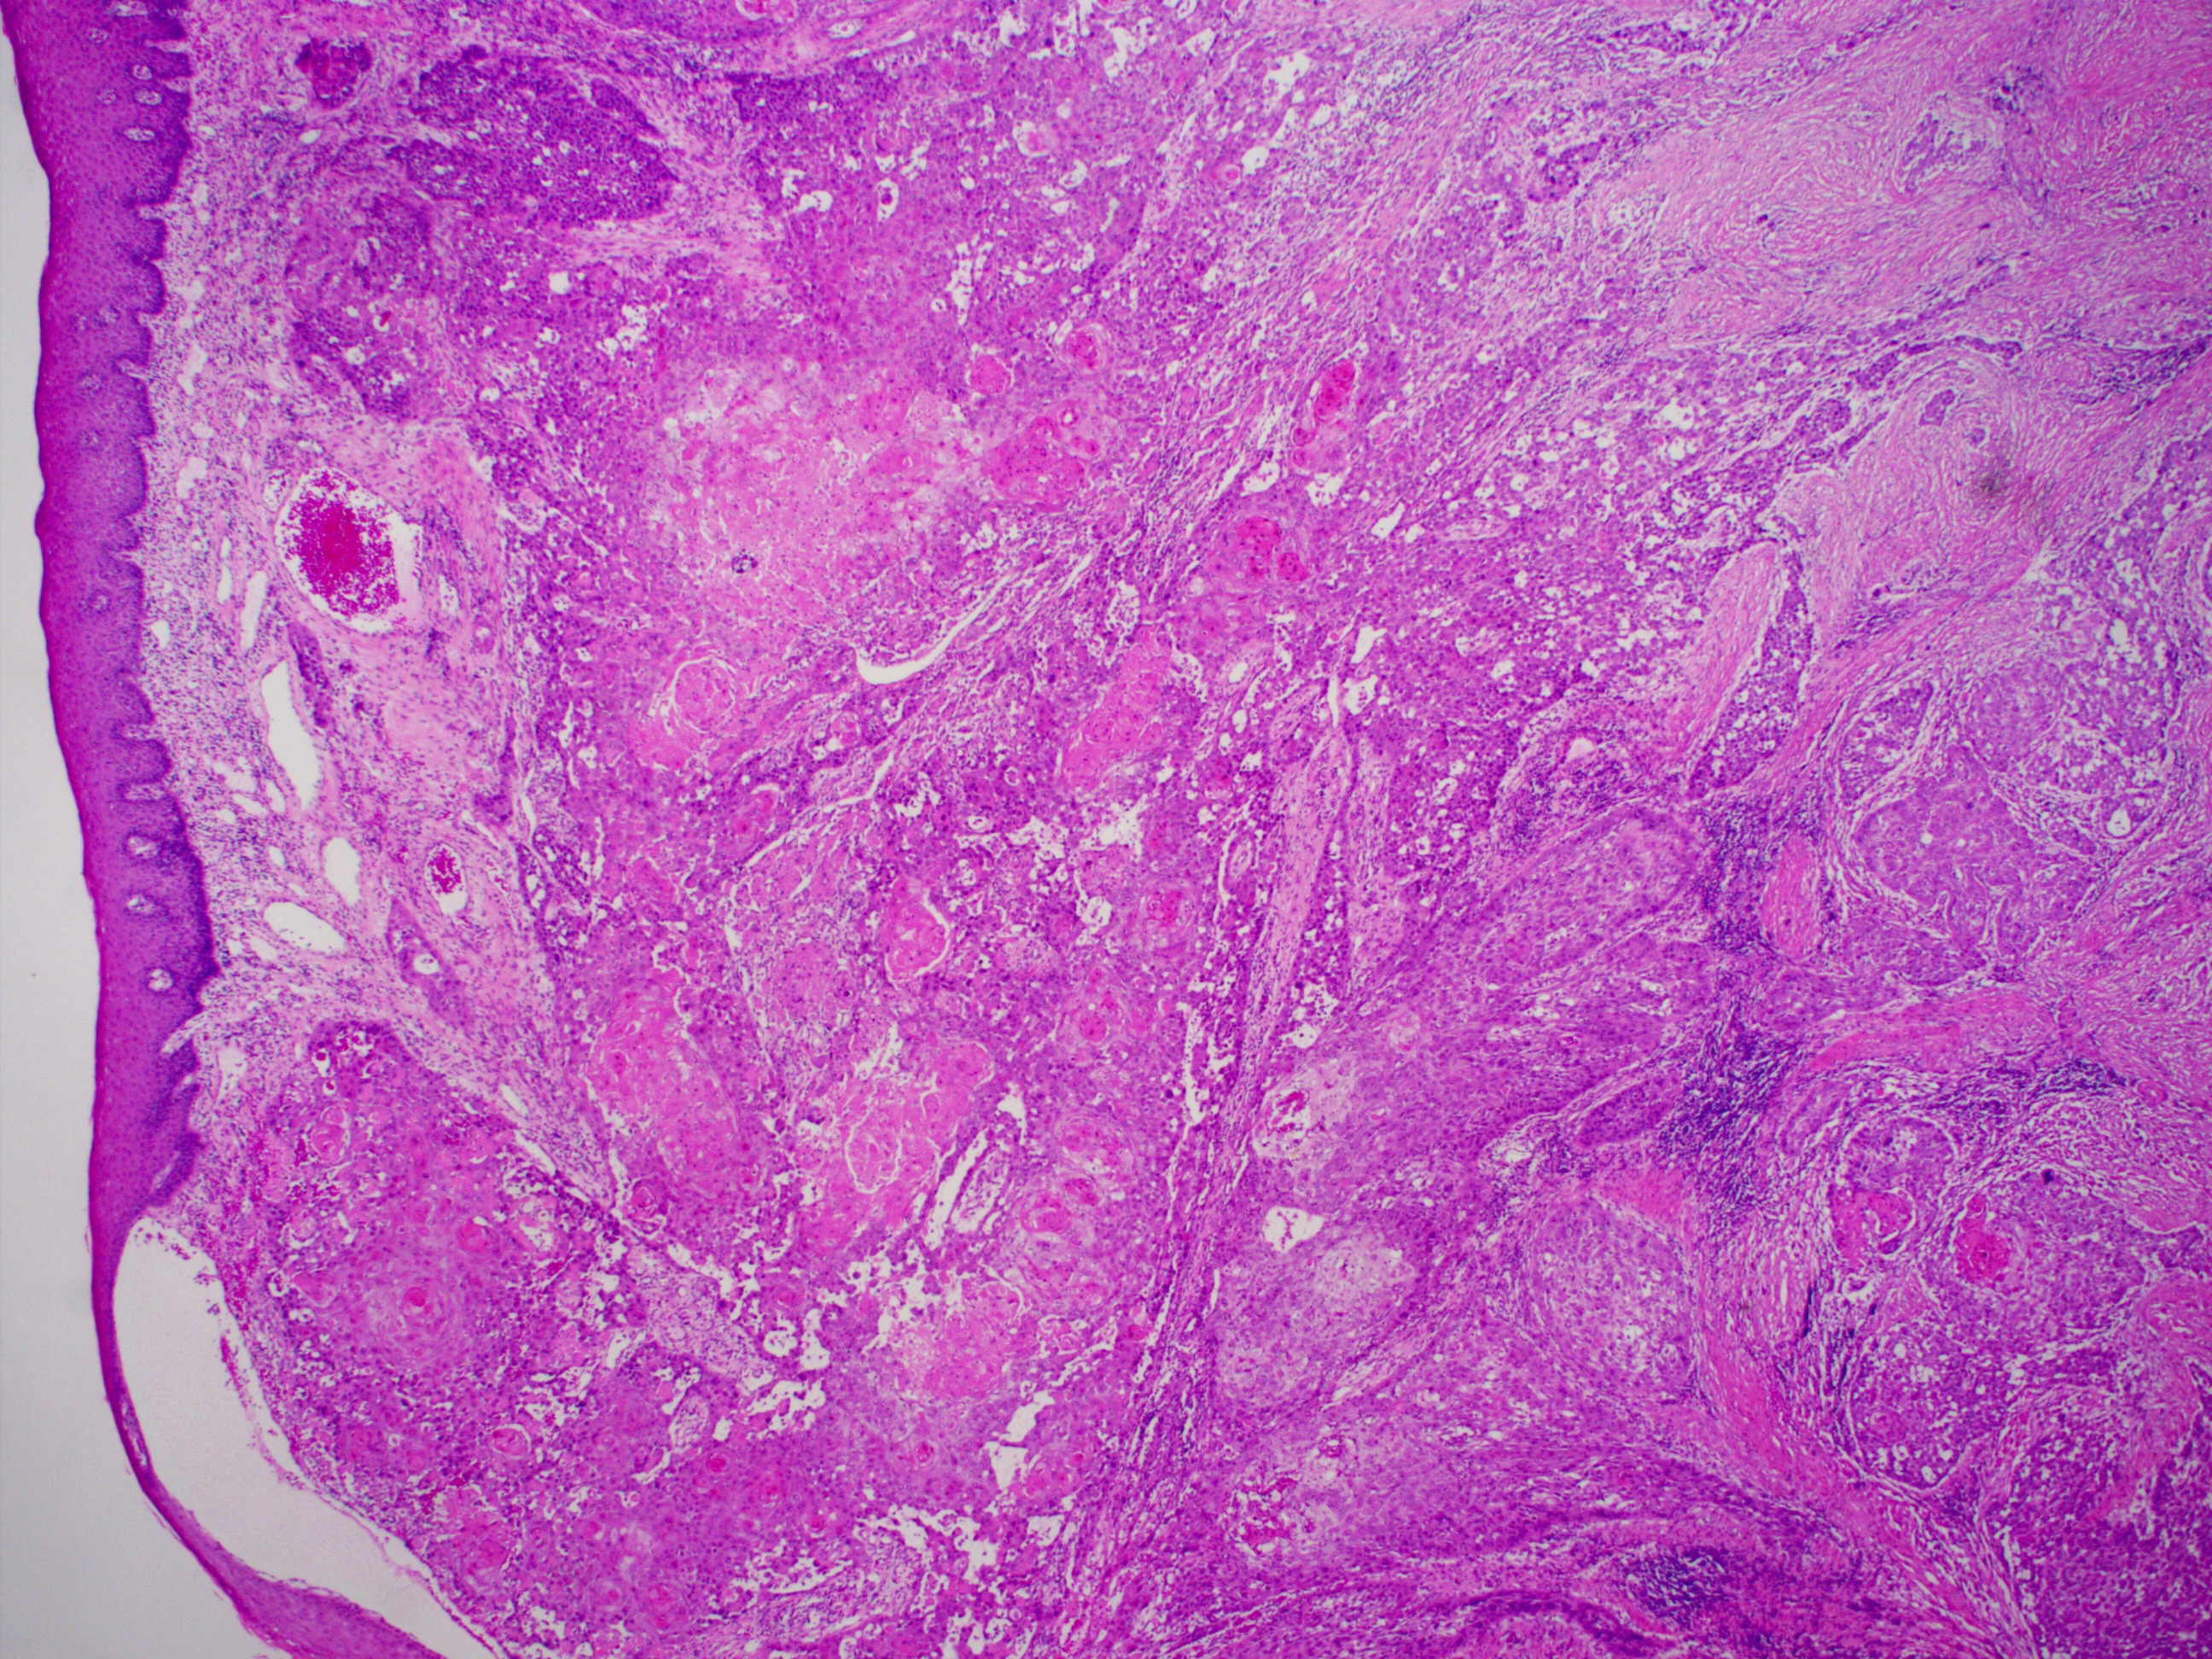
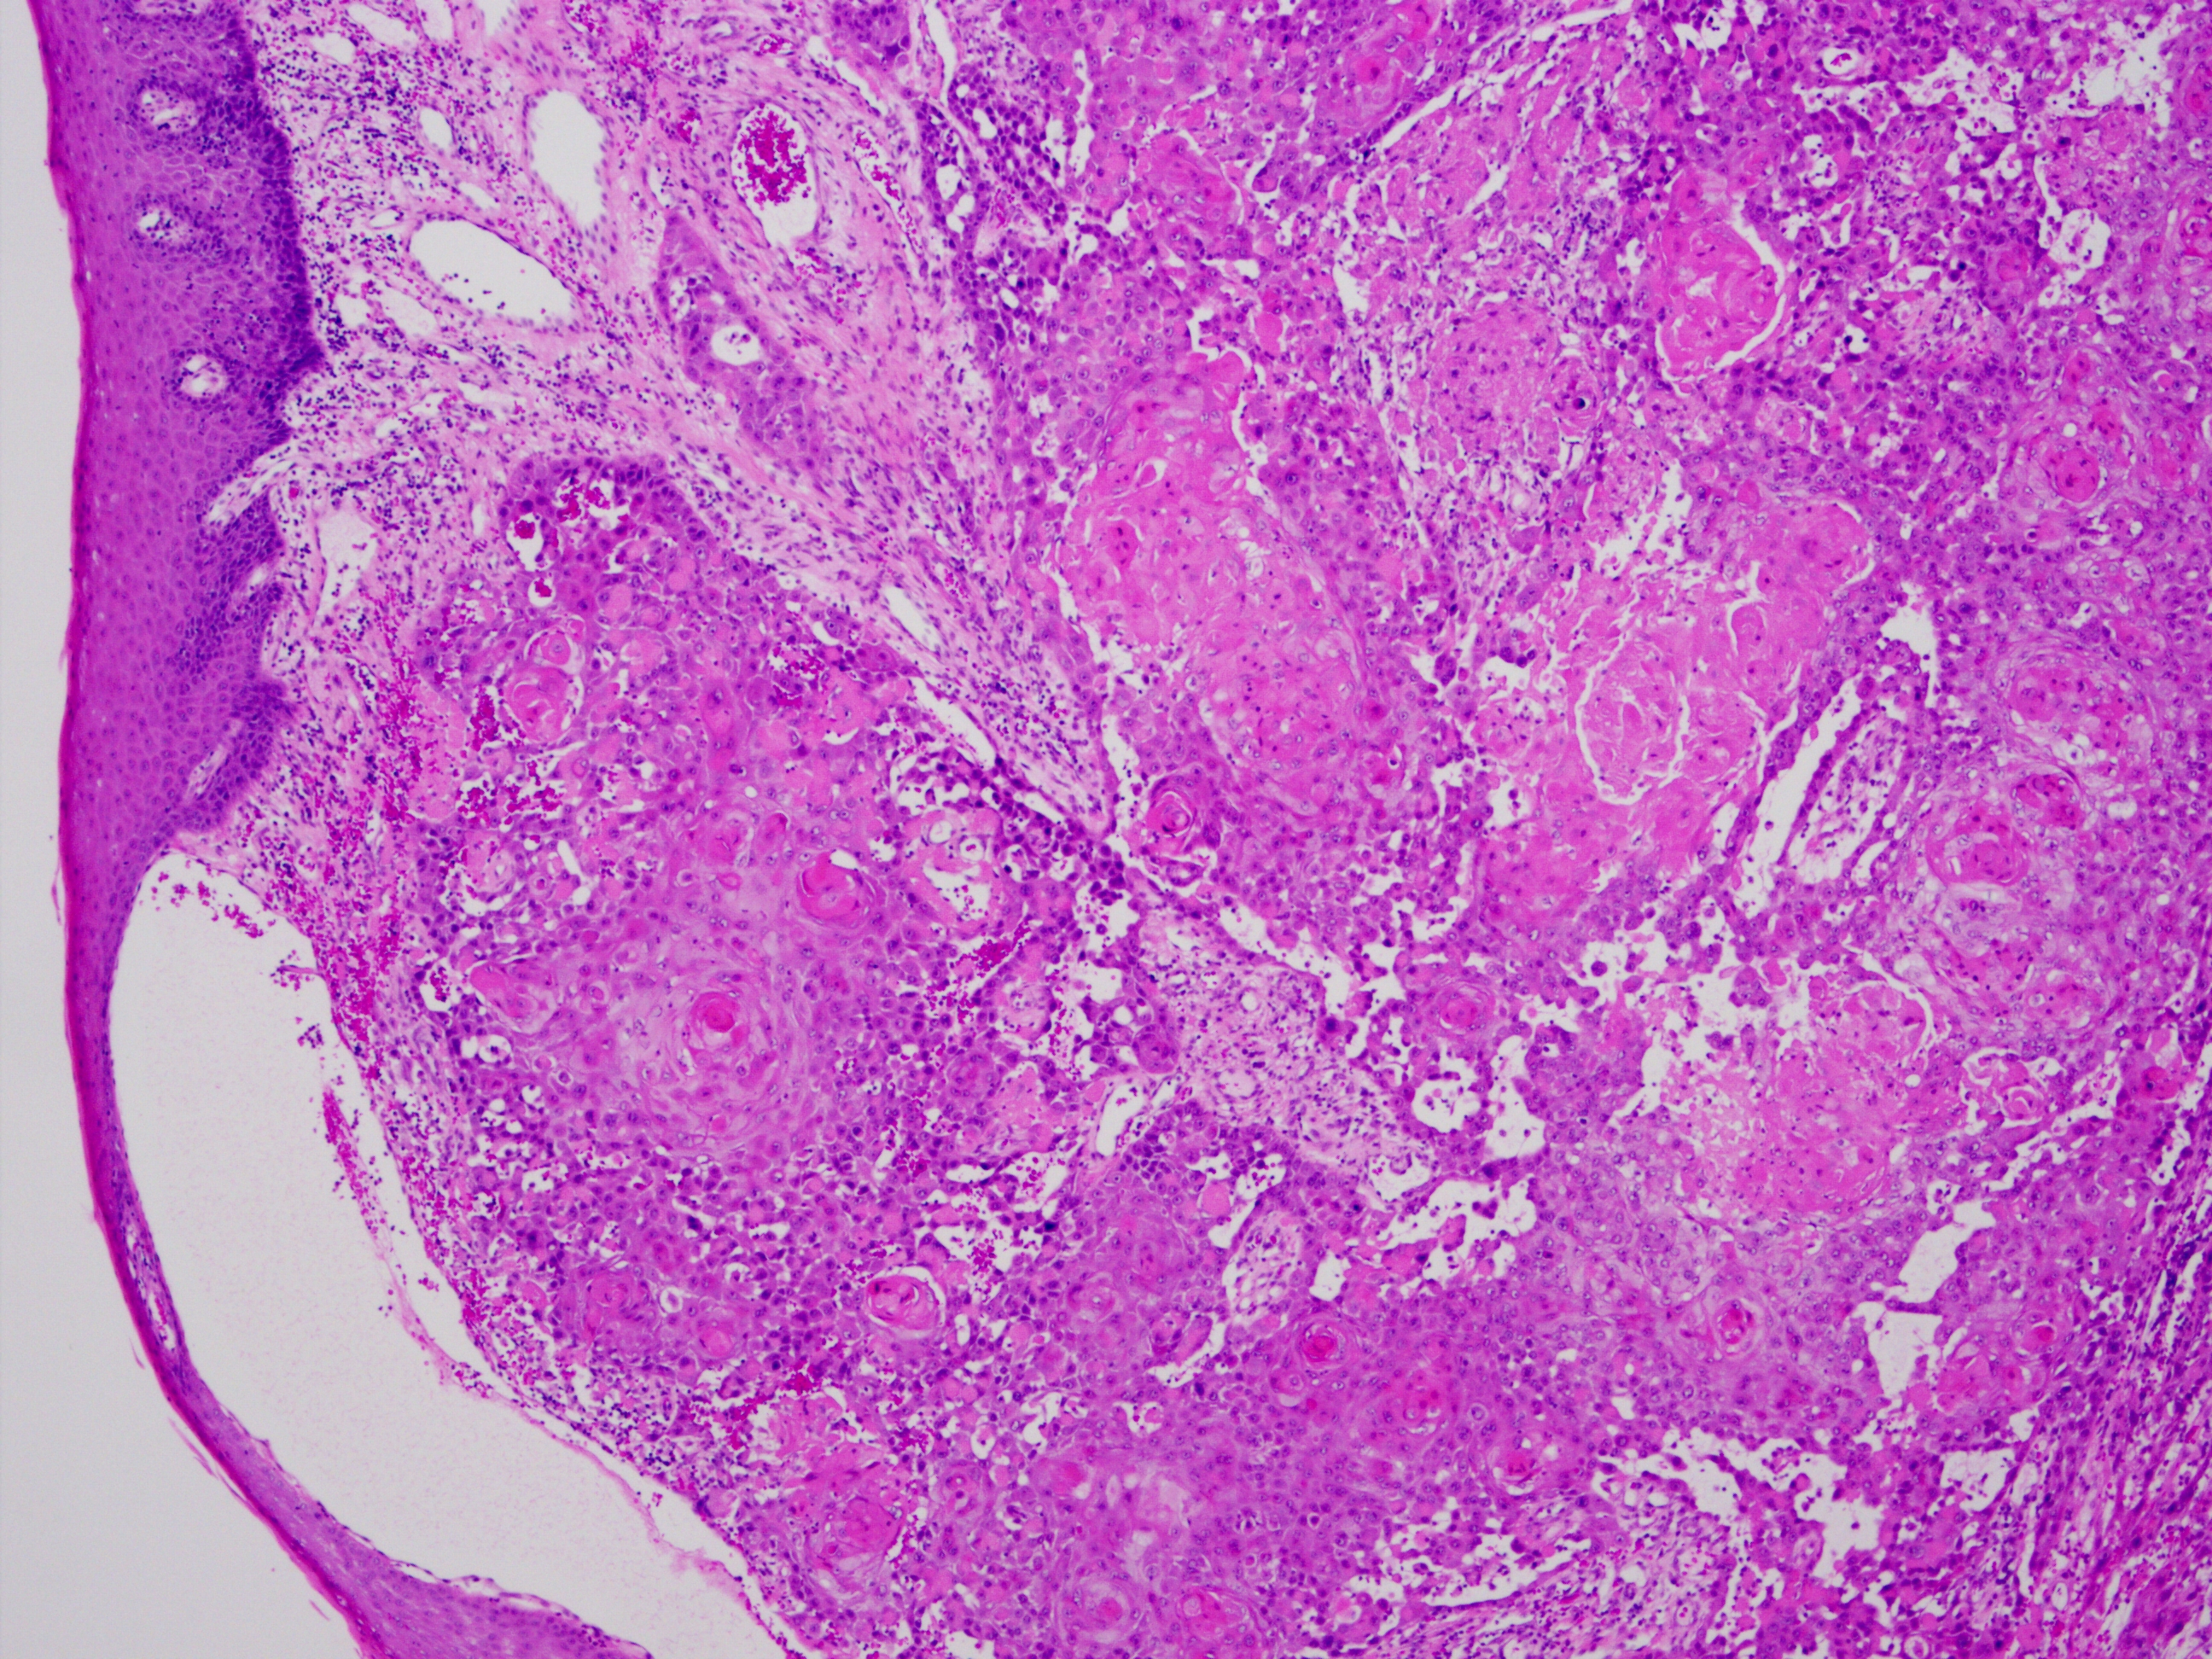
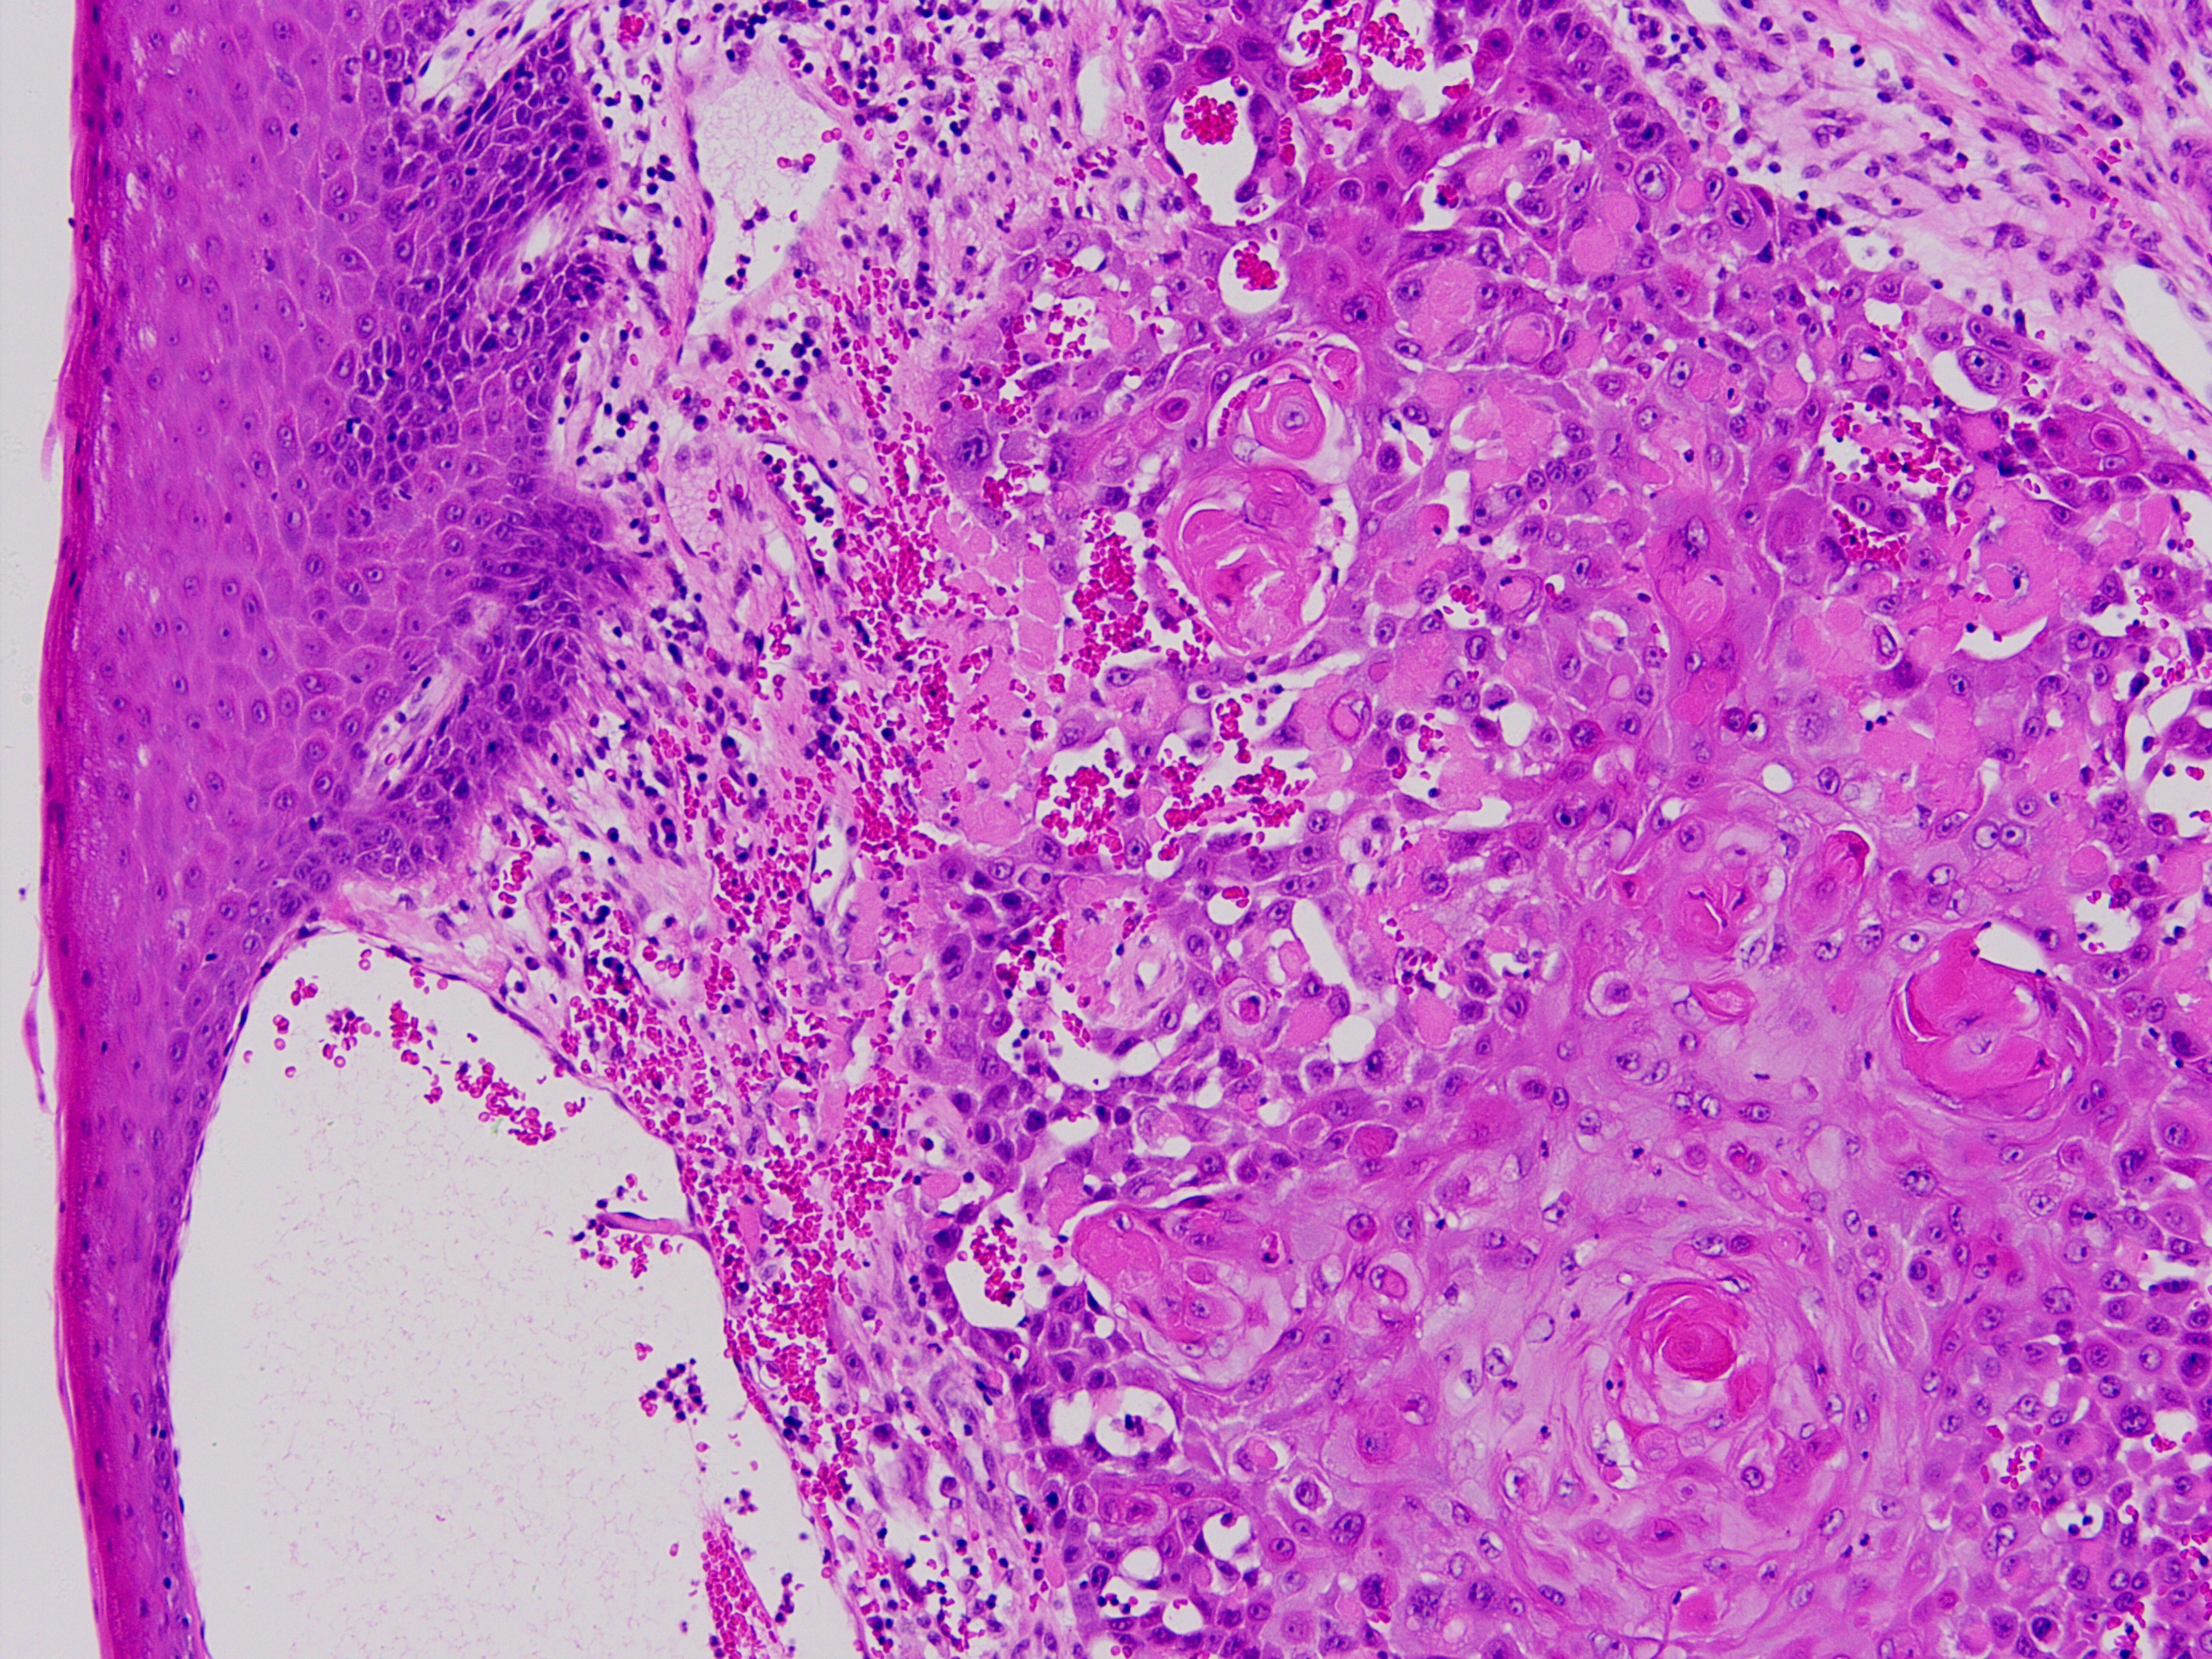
Light microscopy, hematoxylin and eosin stain, tissue from the tongue. In view is the lesion at total magnifications of 20×, 40× and 100×, in that order.
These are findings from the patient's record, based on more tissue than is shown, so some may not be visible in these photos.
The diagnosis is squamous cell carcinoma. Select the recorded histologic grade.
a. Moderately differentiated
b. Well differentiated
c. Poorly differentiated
Answer: a. Moderately differentiated.
Recorded findings include lymph node metastasis. The record does not list perineural invasion (PNI) or vascular invasion. The resection margin was clear of tumor.